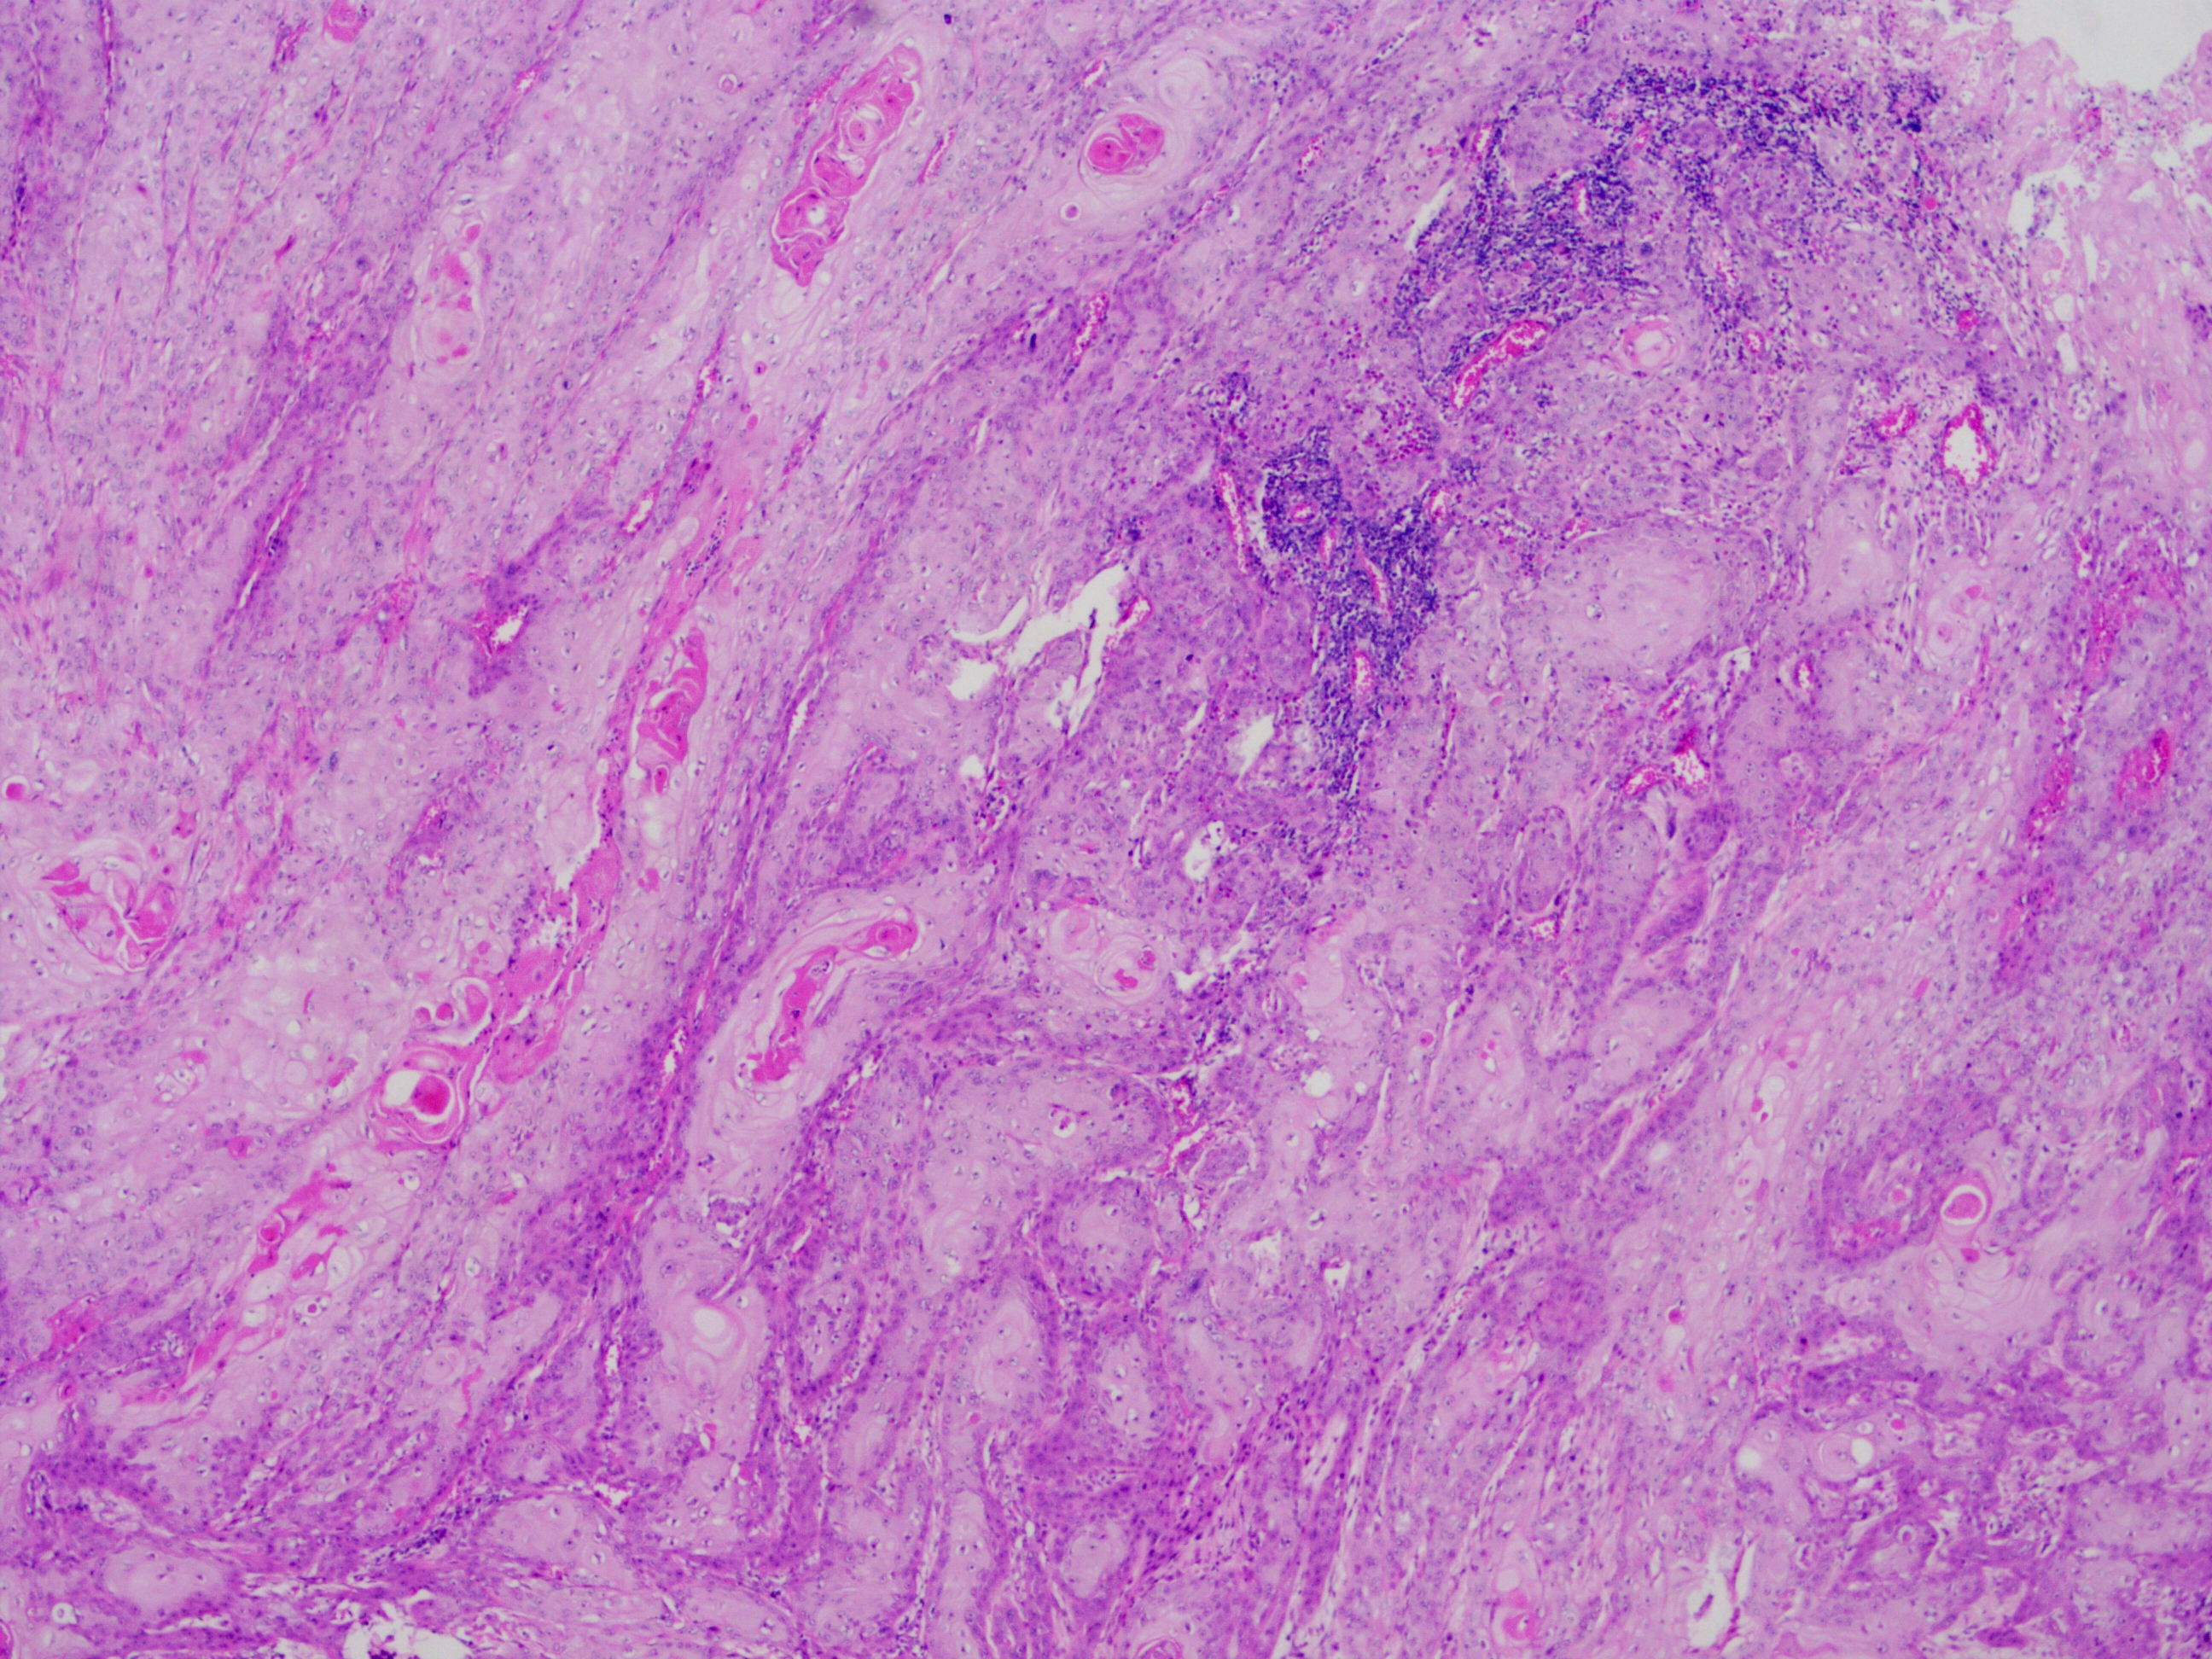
Image 1: H&E stain, total magnification 40×.
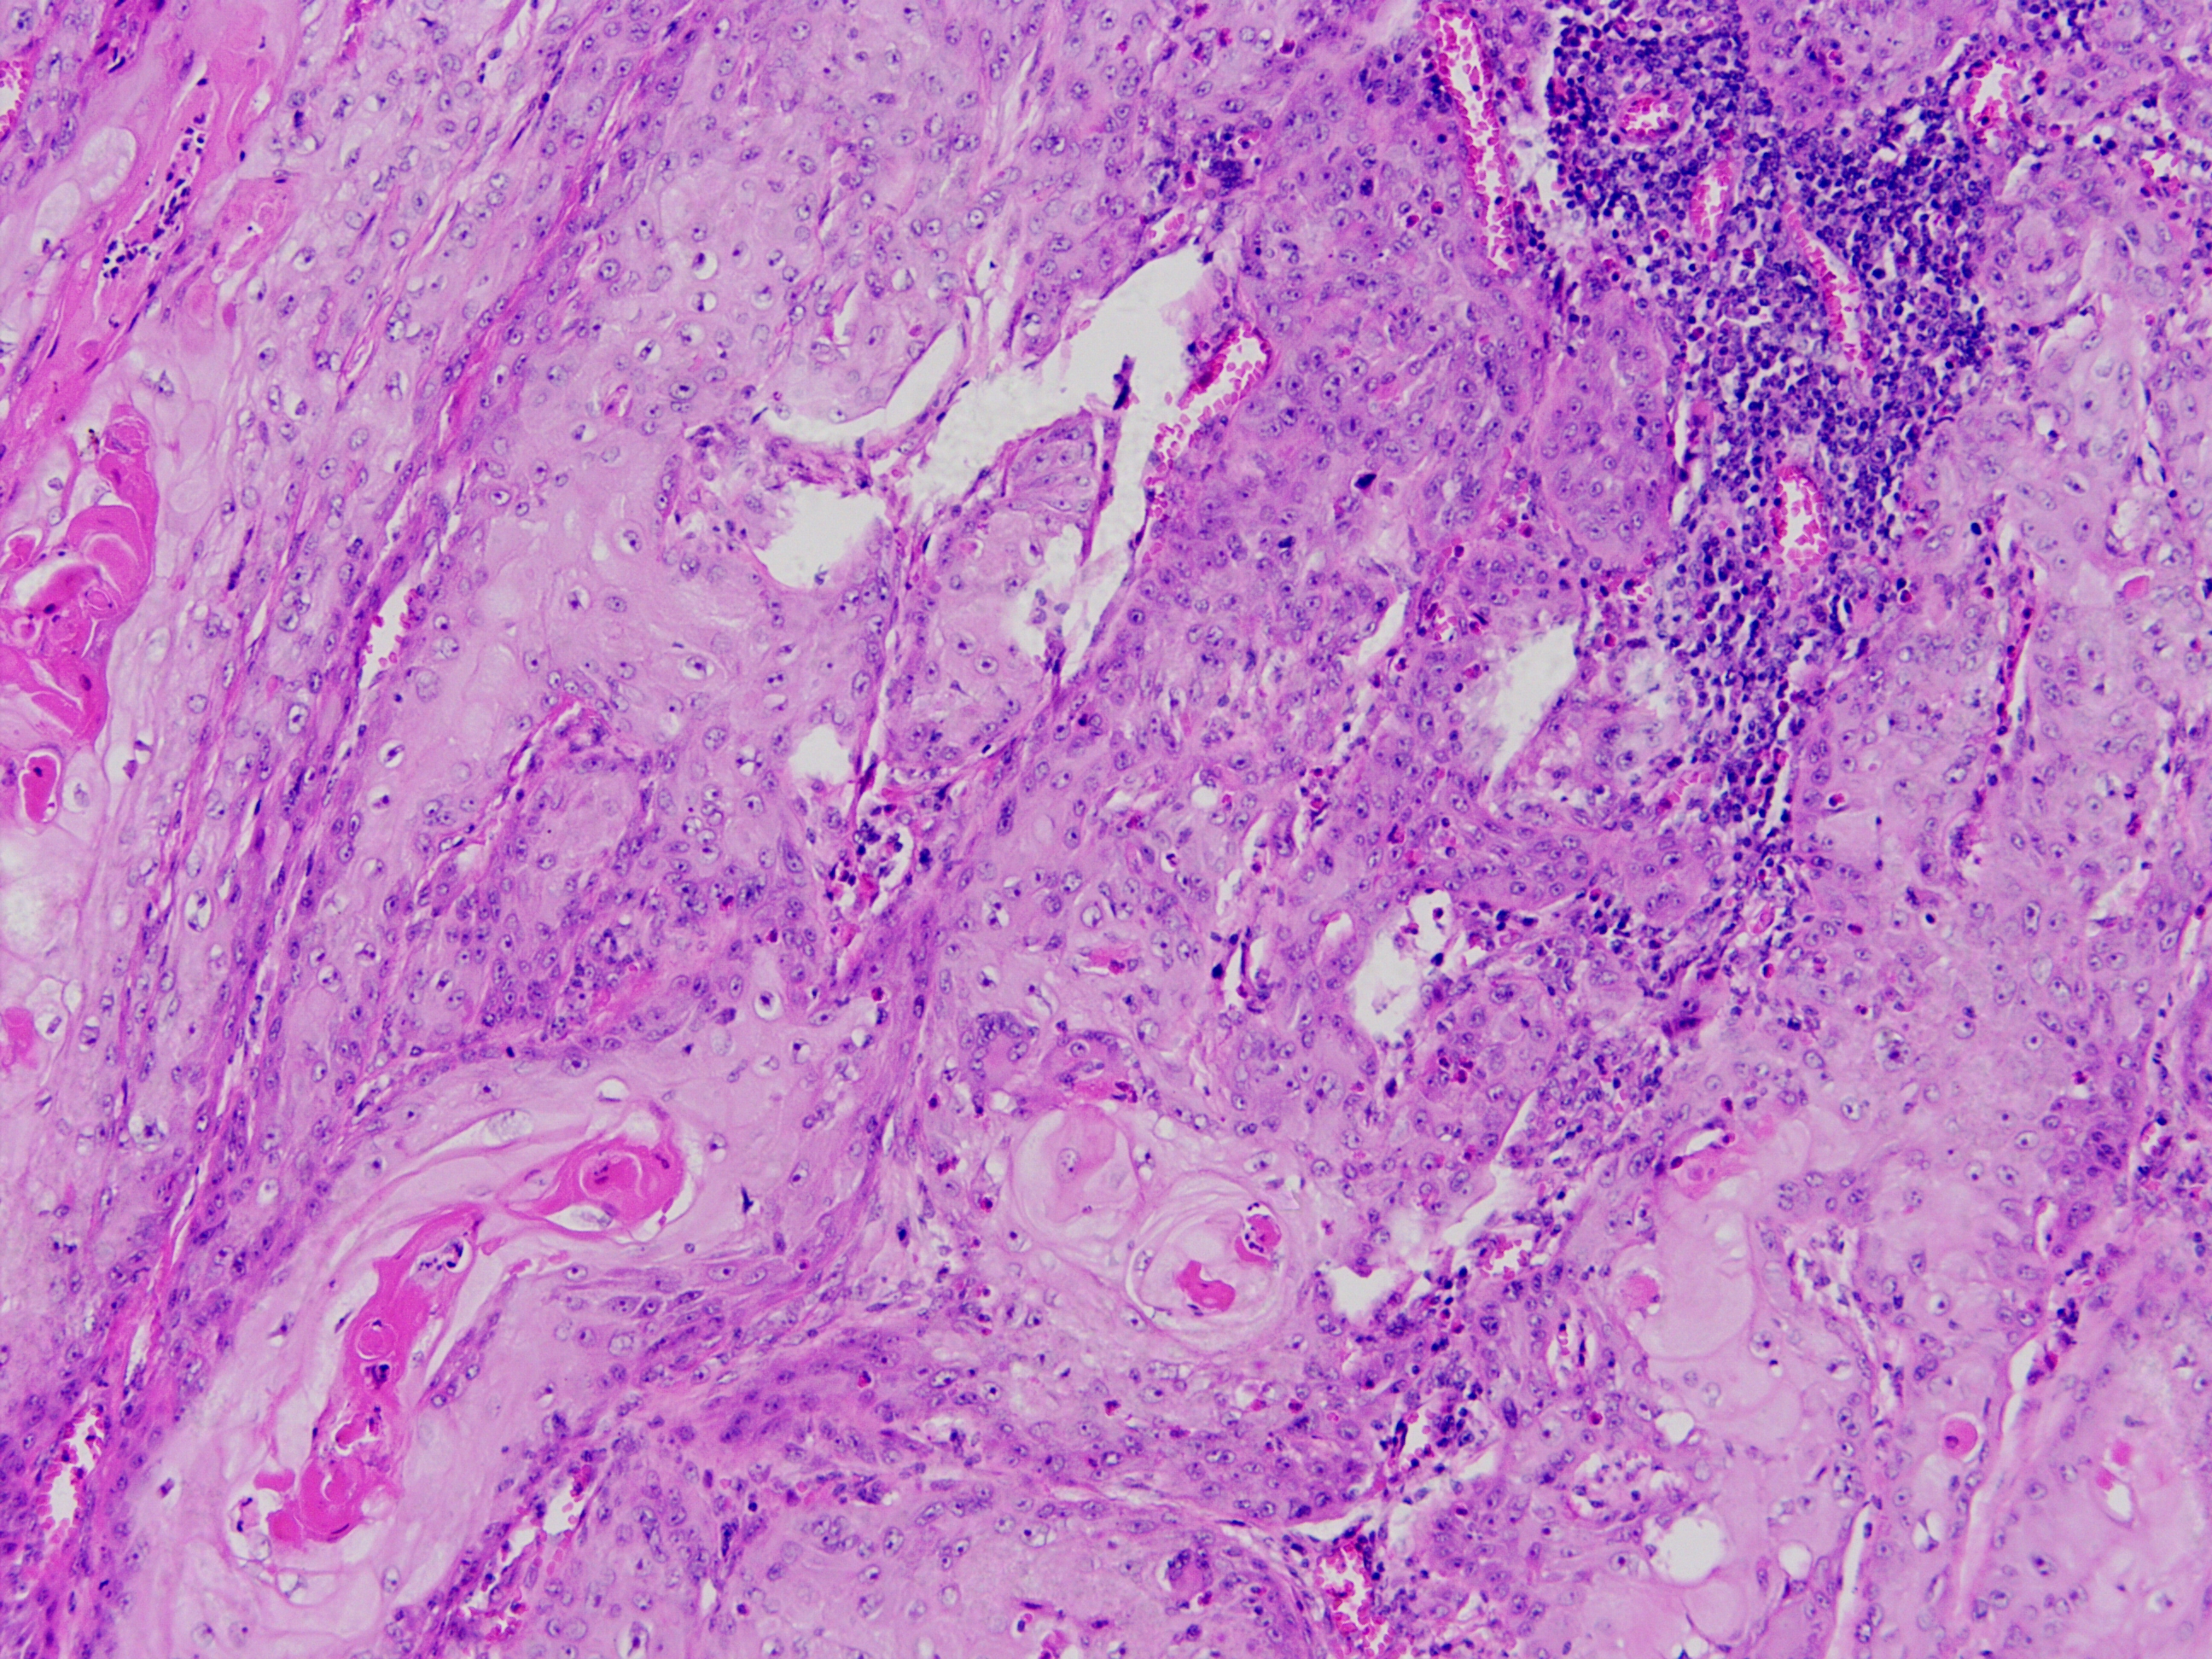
Image 2: H&E stain, total magnification 100×.
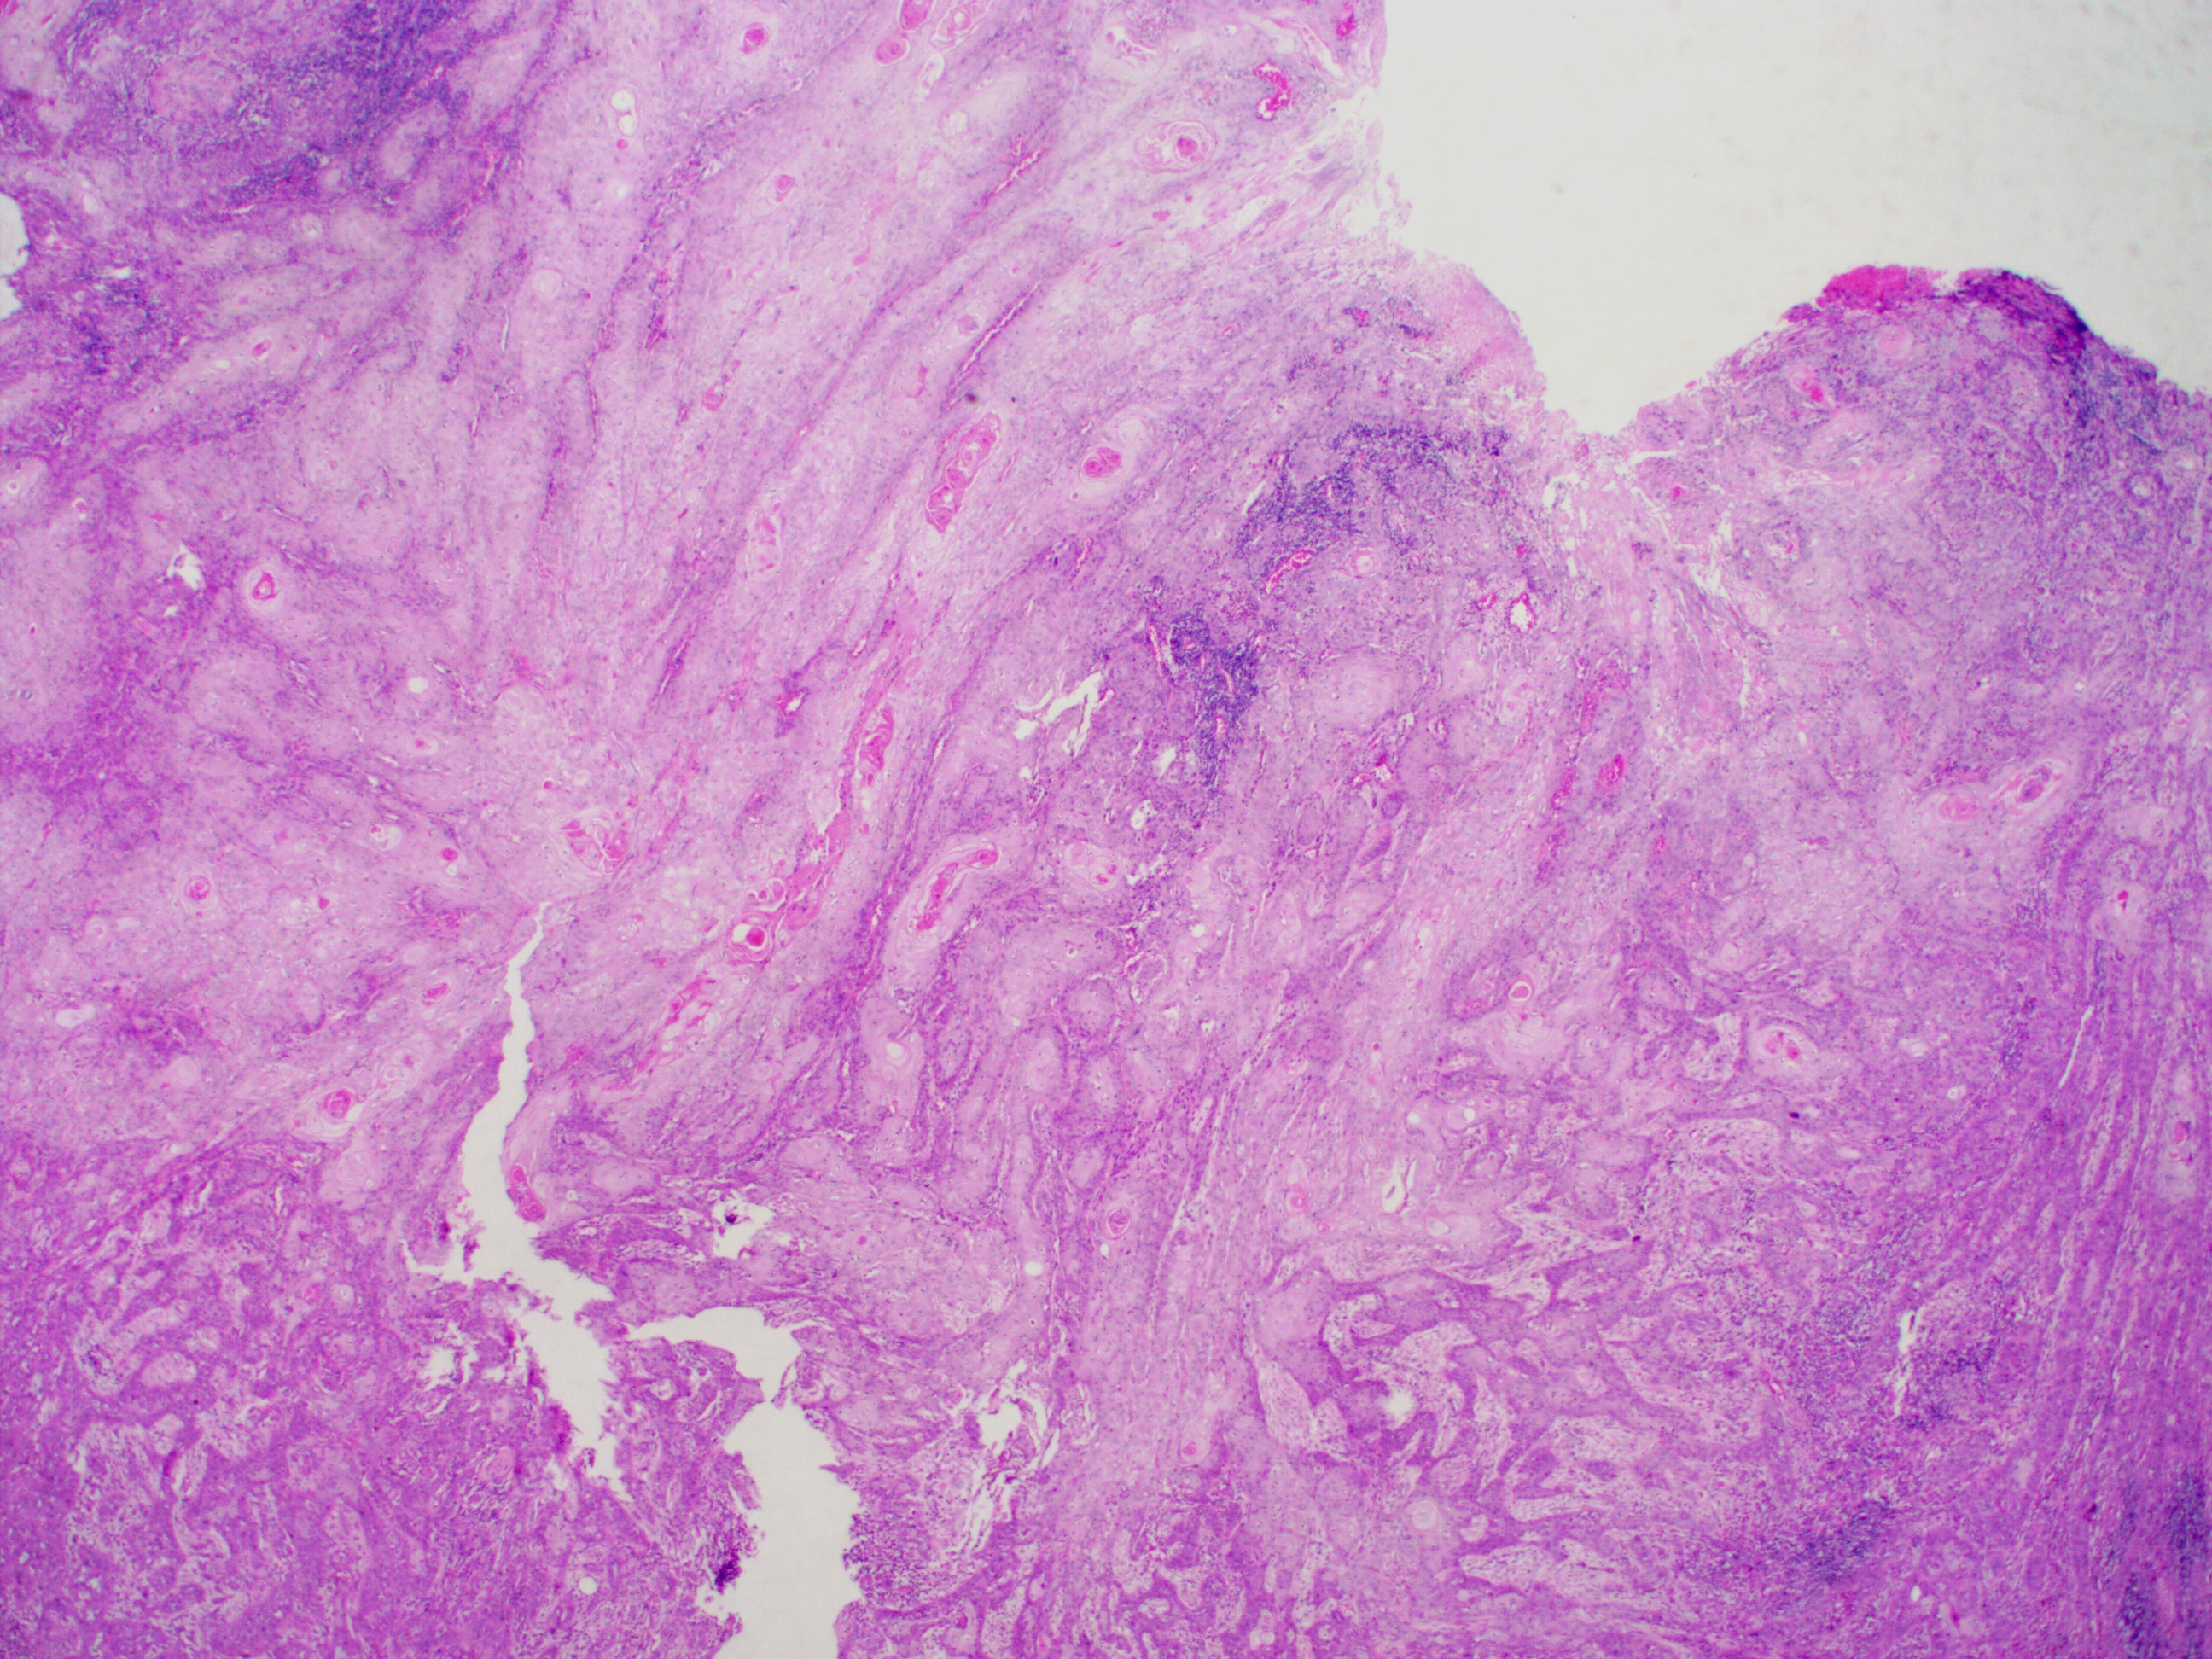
Image 3: H&E stain, total magnification 20×.
H&E section from the inner cheek showing the center of the lesion.
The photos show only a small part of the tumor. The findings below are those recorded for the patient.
The tumor was diagnosed as oral squamous cell carcinoma, well differentiated. The record shows no intravascular tumor emboli, perineural invasion or metastasis to head and neck lymph nodes. The record gives the surgical margin as clear of tumor.